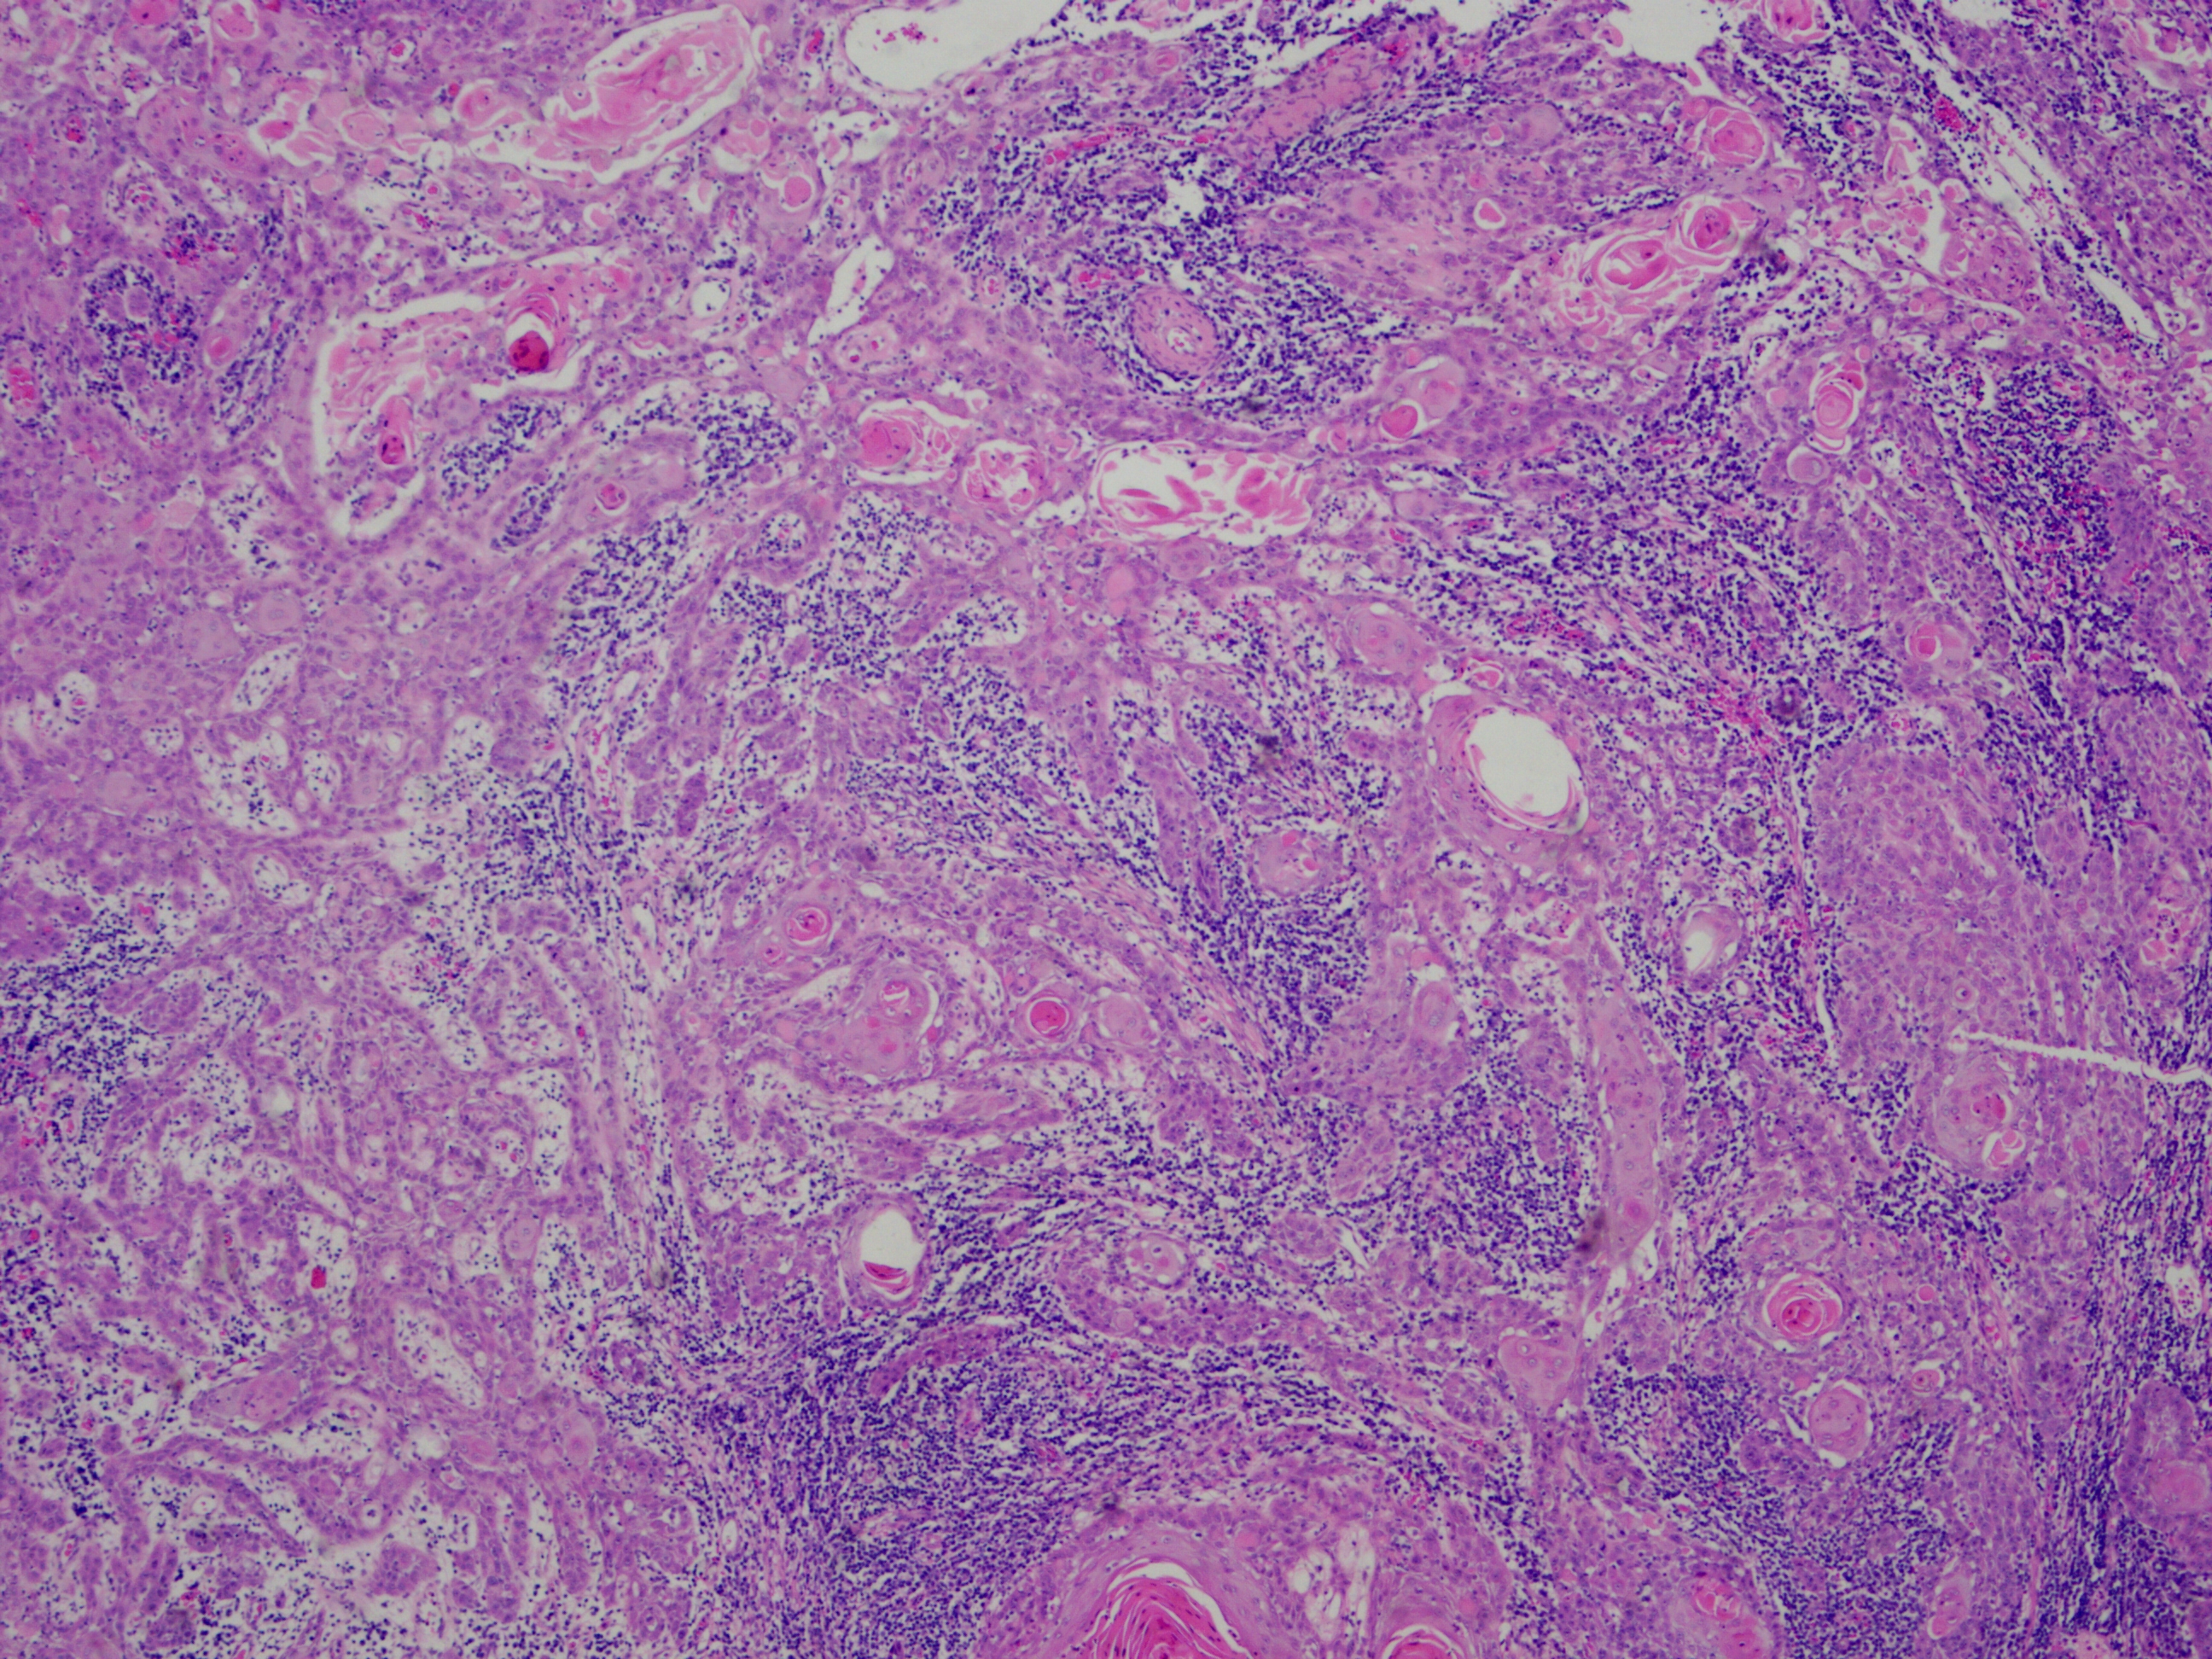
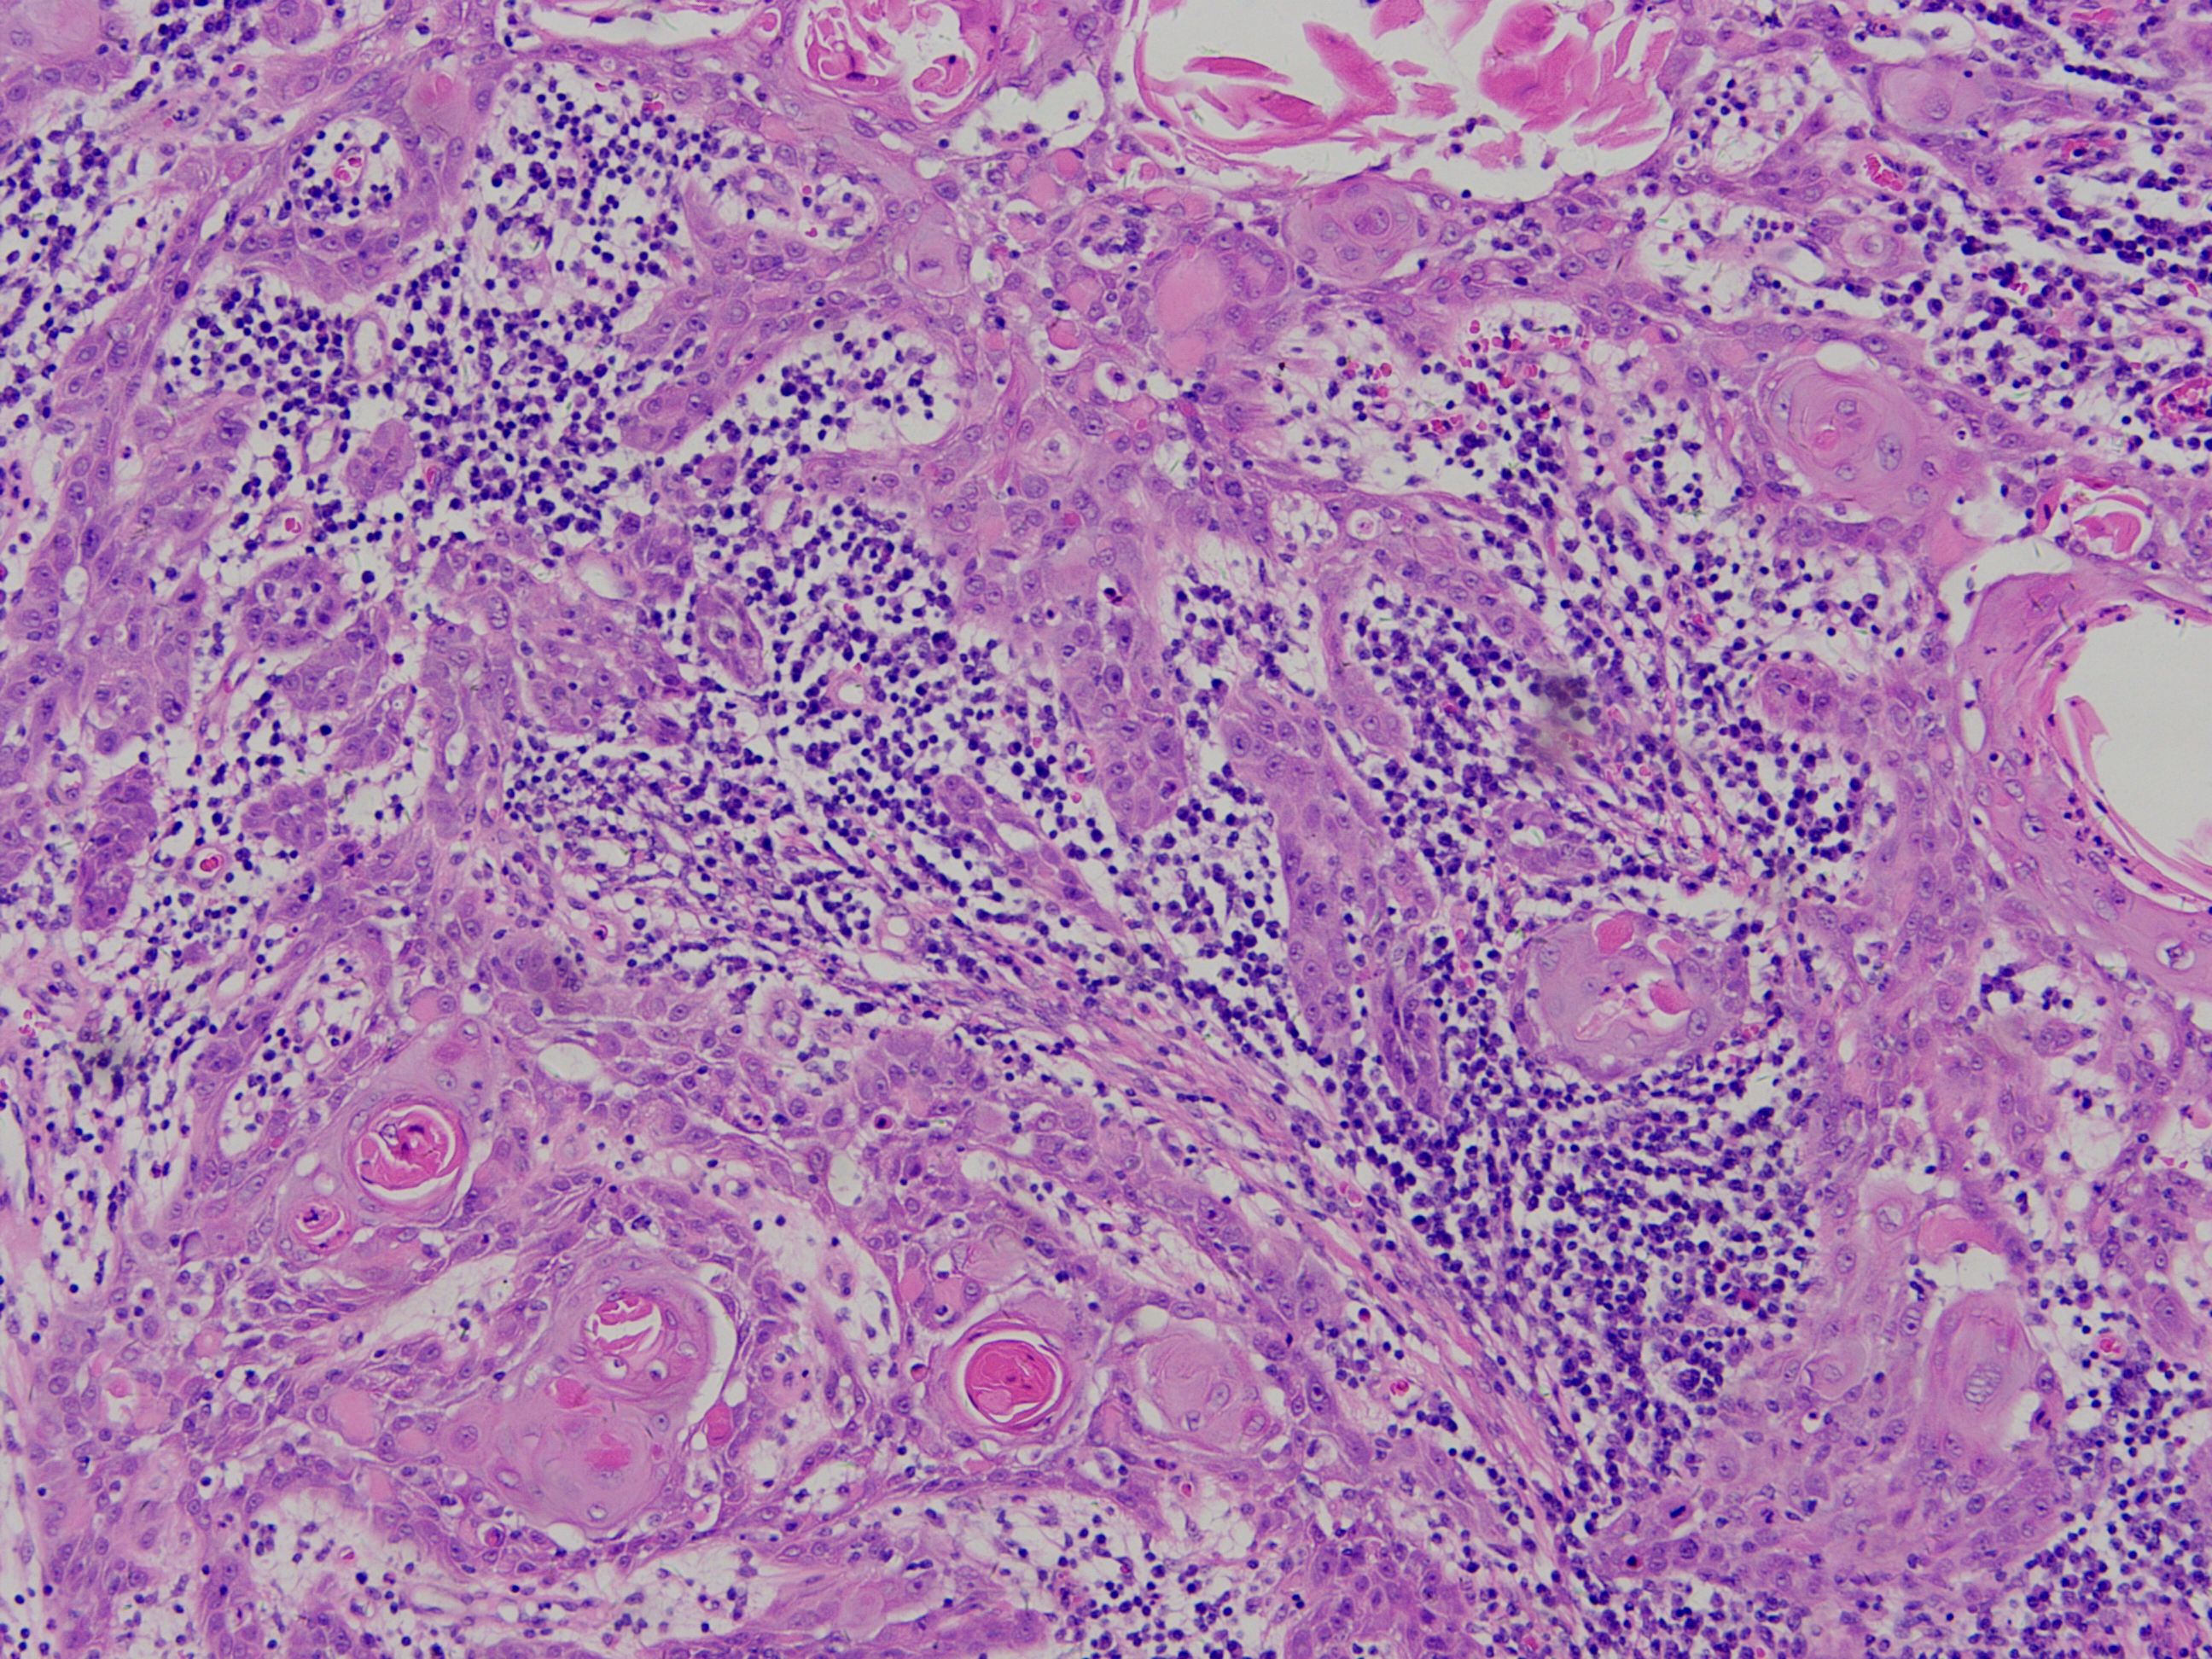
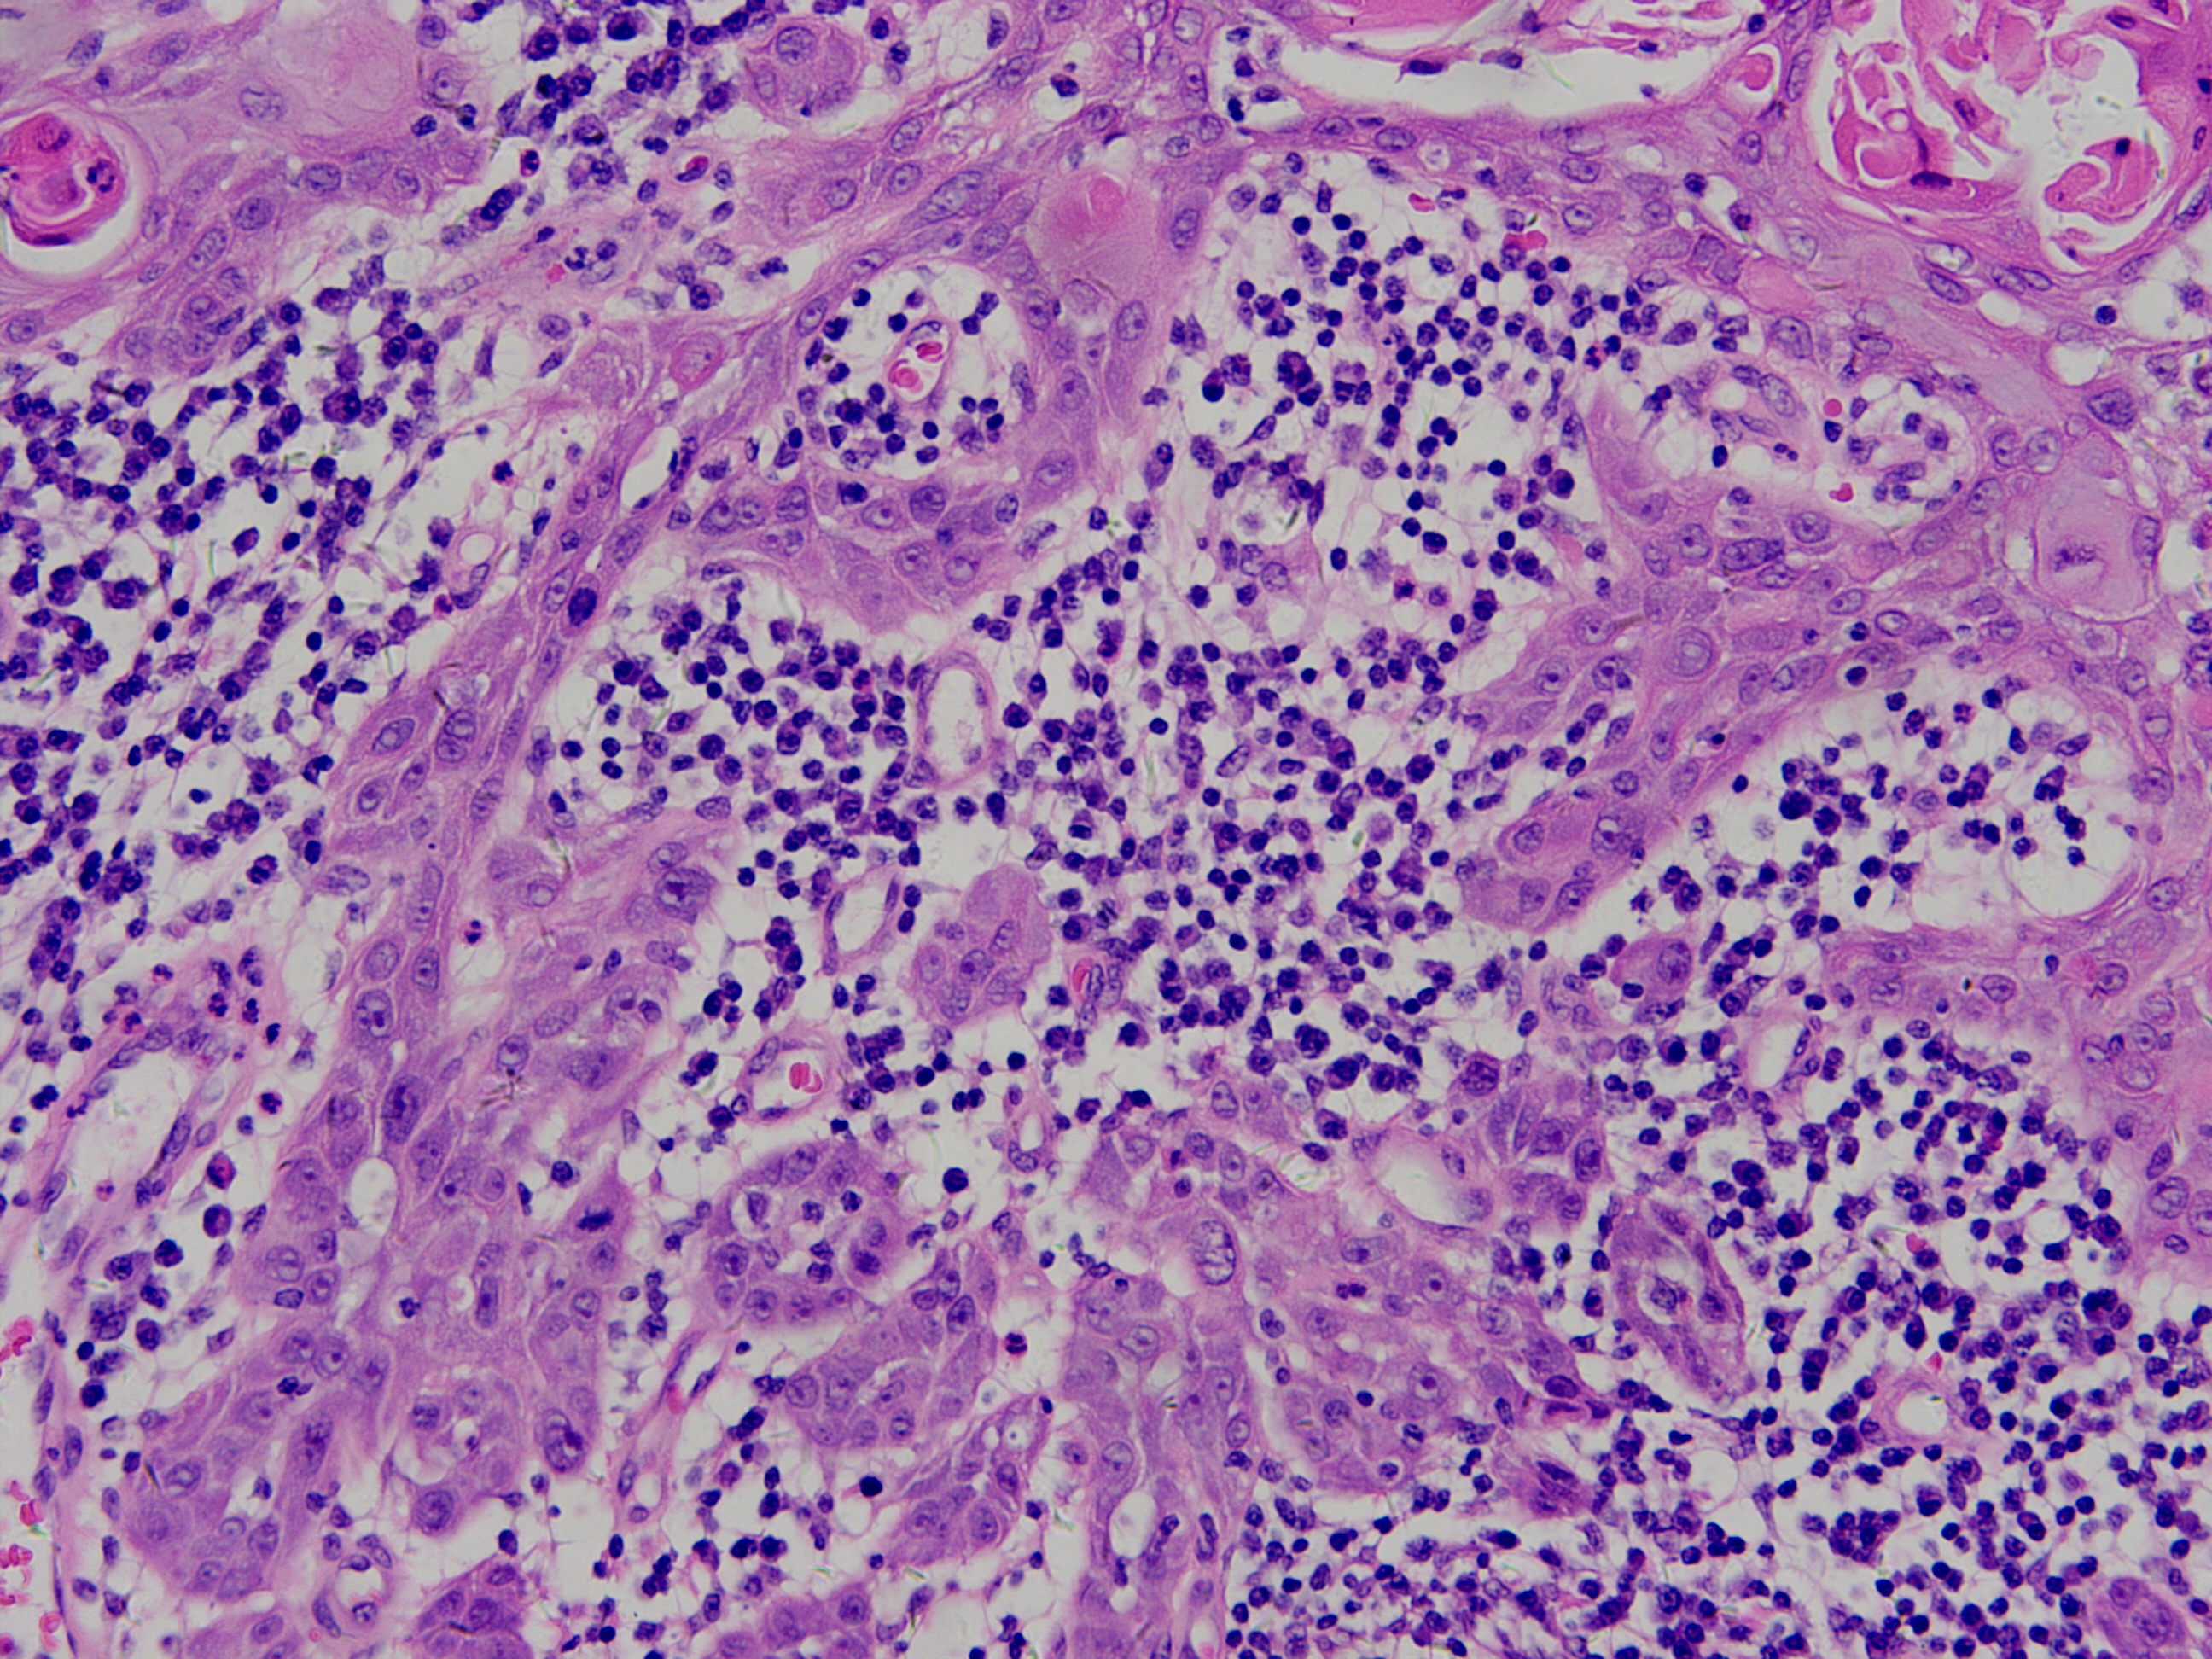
Histology of a lesion of the gingiva or jaw (H&E). The pathologist photographed the tumor core at ×40, ×100 and ×200, in that order.
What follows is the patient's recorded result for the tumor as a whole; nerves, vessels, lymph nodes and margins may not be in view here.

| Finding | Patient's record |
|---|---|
| Diagnosis | squamous cell carcinoma |
| Tumor differentiation | moderately differentiated |
| Vascular invasion | not recorded |
| Perineural invasion | not recorded |
| Regional lymph node metastasis | recorded |
| Surgical margin | clear of tumor |